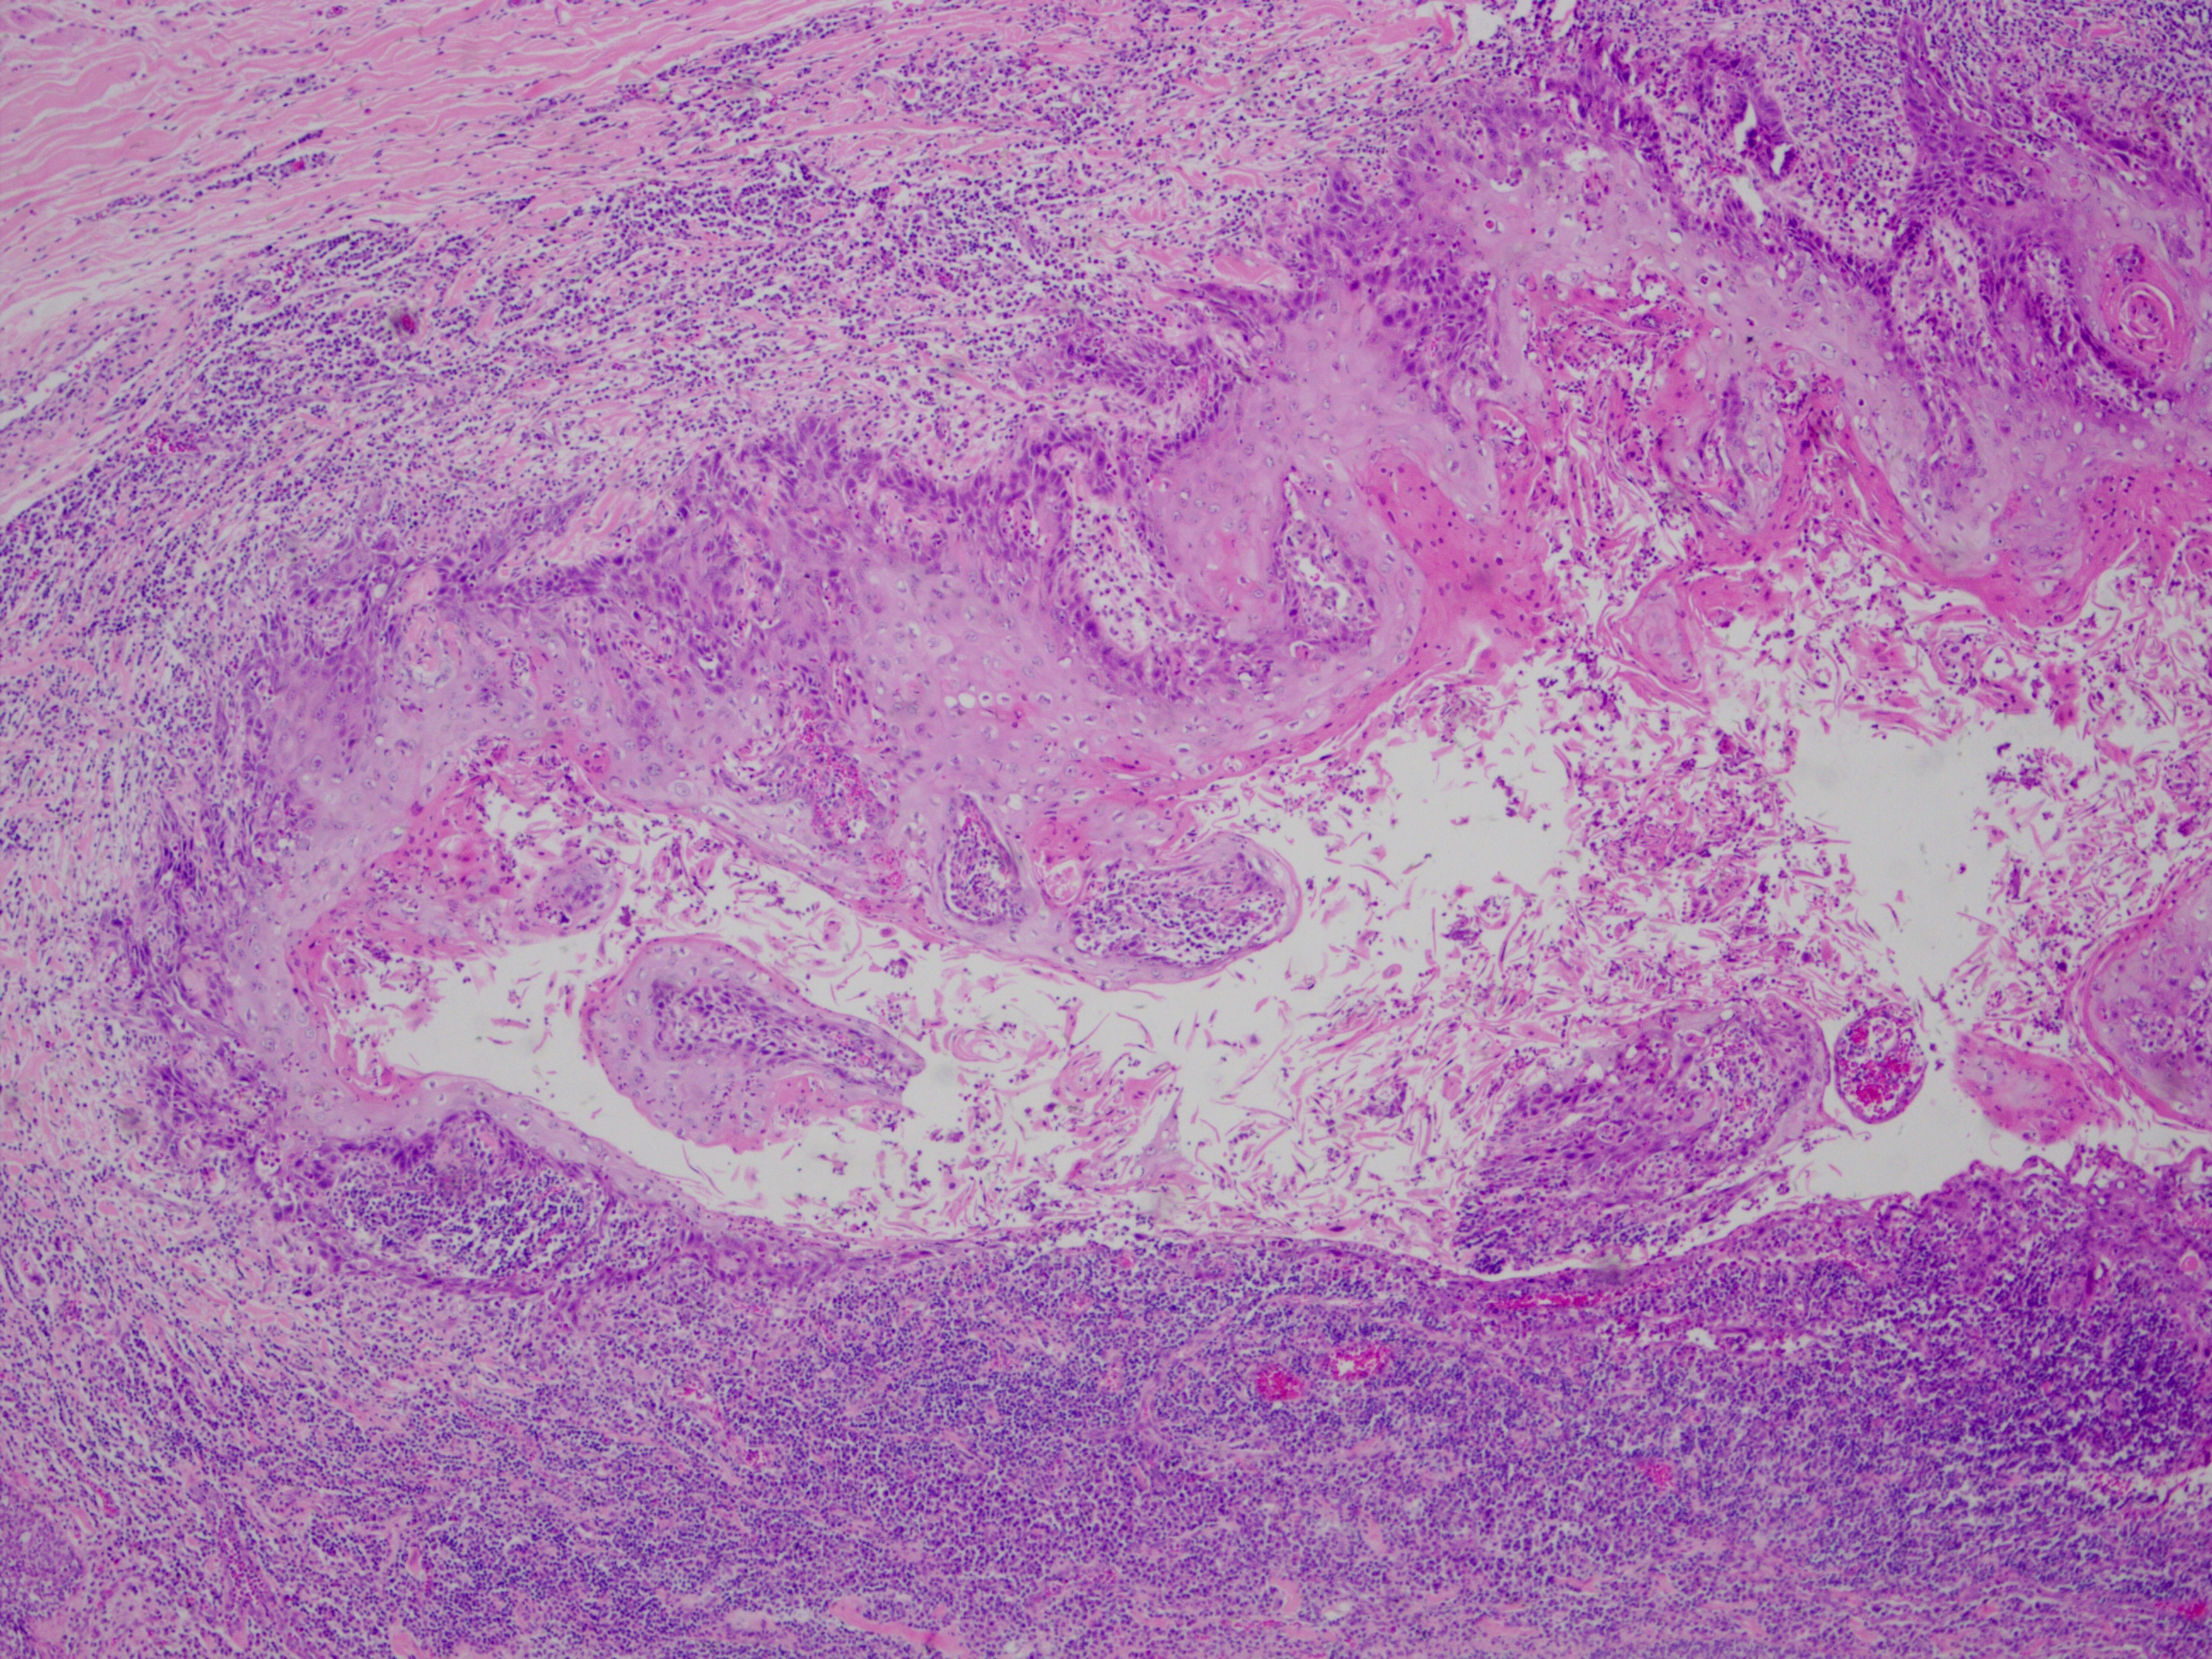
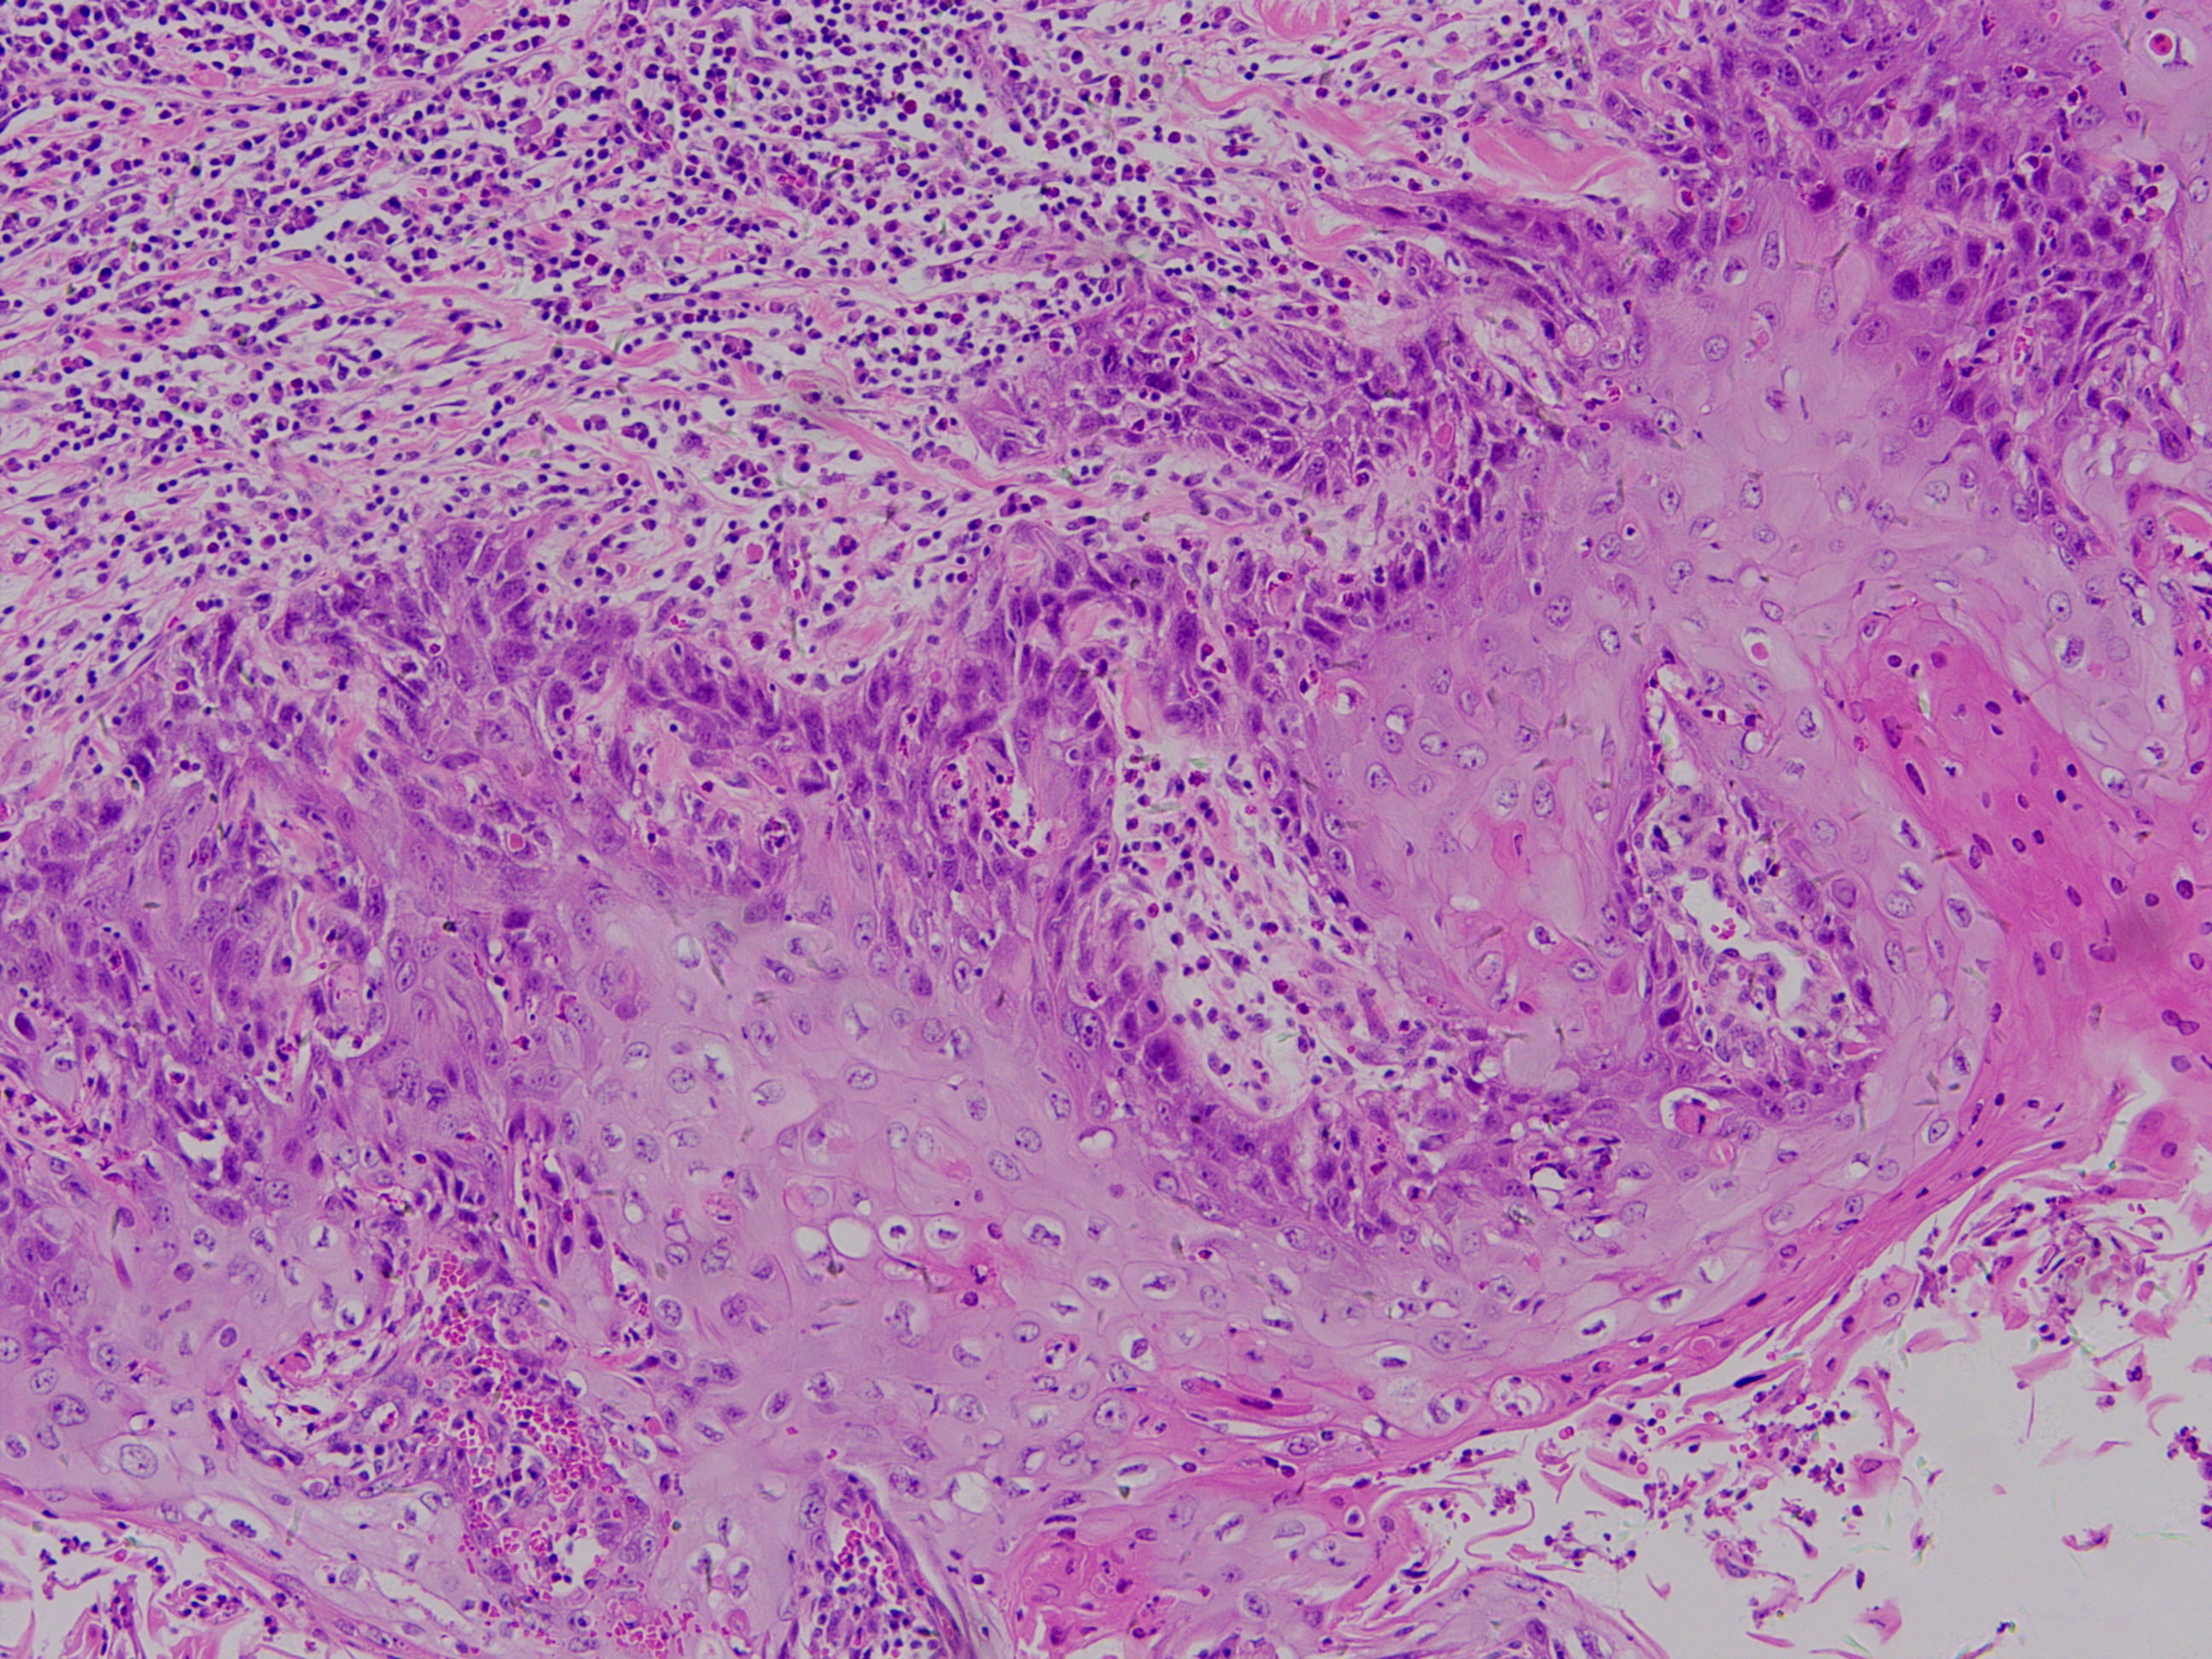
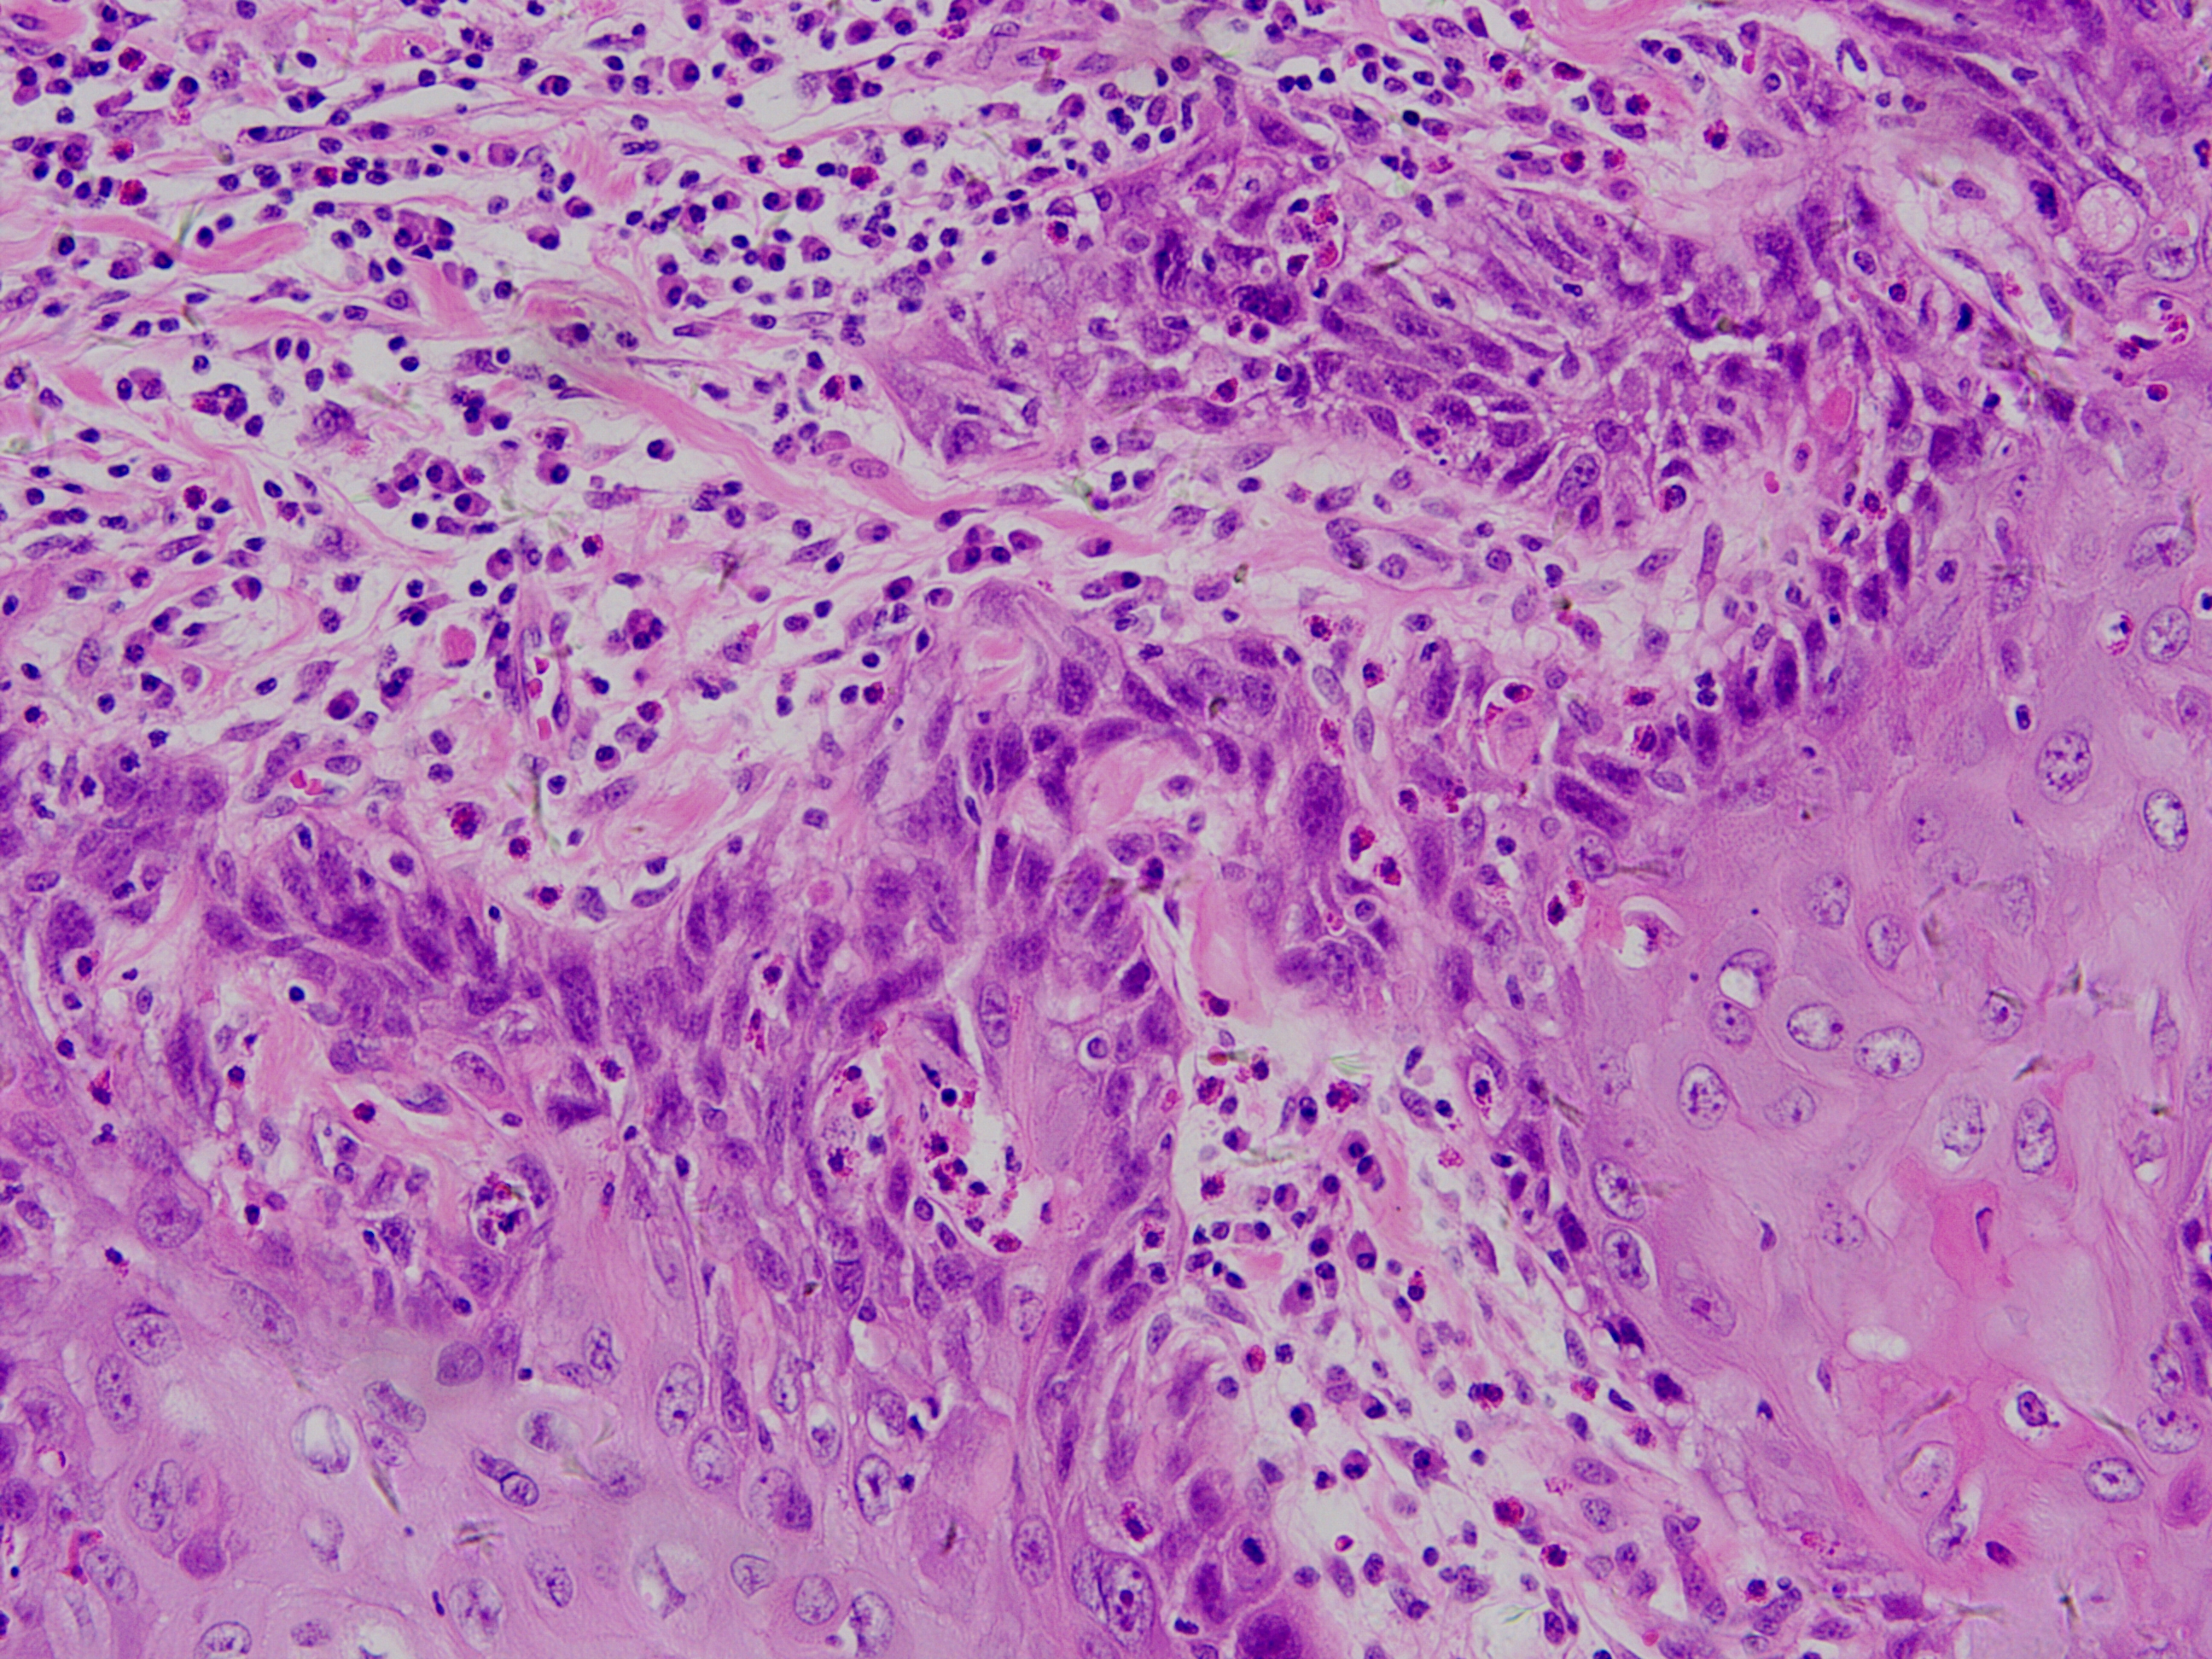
Formalin-fixed, paraffin-embedded tissue from the inner cheek, stained with H&E; three views of one area from the tumor core at original magnifications of x40, x100 and x200, in that order.
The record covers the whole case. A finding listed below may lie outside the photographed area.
{
  "diagnosis": "squamous cell carcinoma",
  "differentiation": "moderately differentiated",
  "recorded_in_chart": {
    "perineural_invasion": false,
    "vascular_invasion": false,
    "lymph_node_metastasis": false,
    "surgical_margin": "clear of tumor"
  }
}